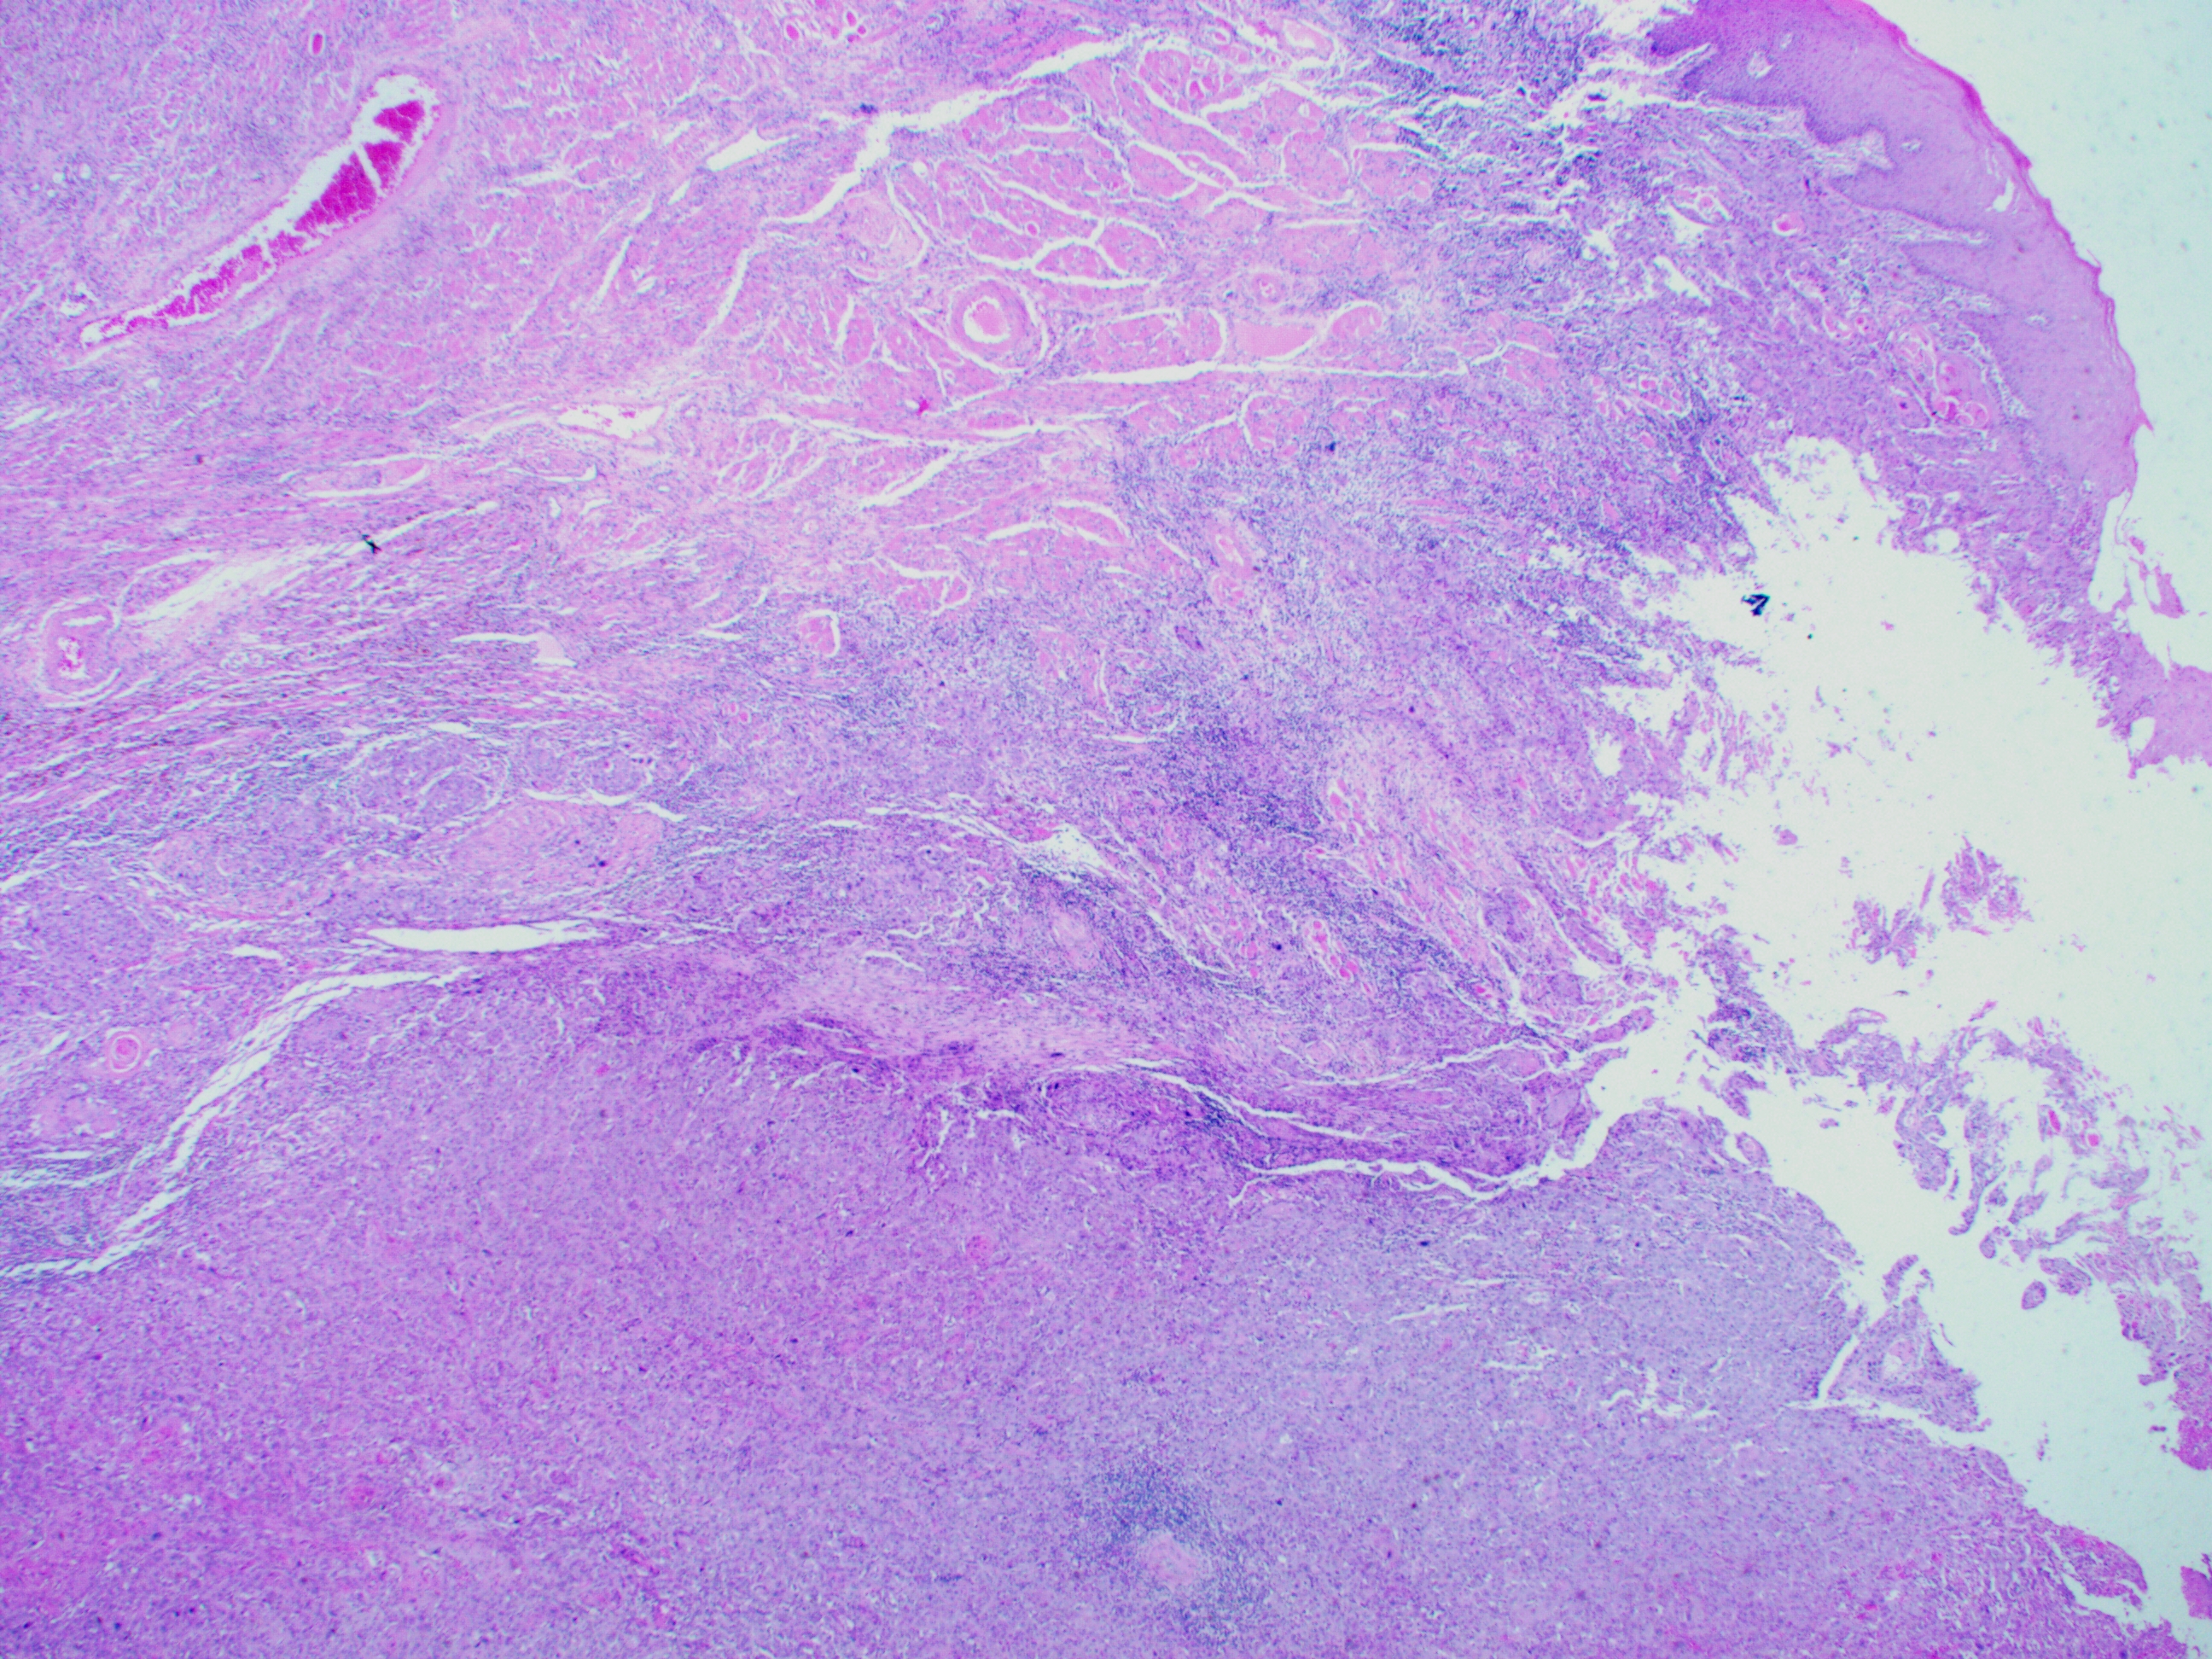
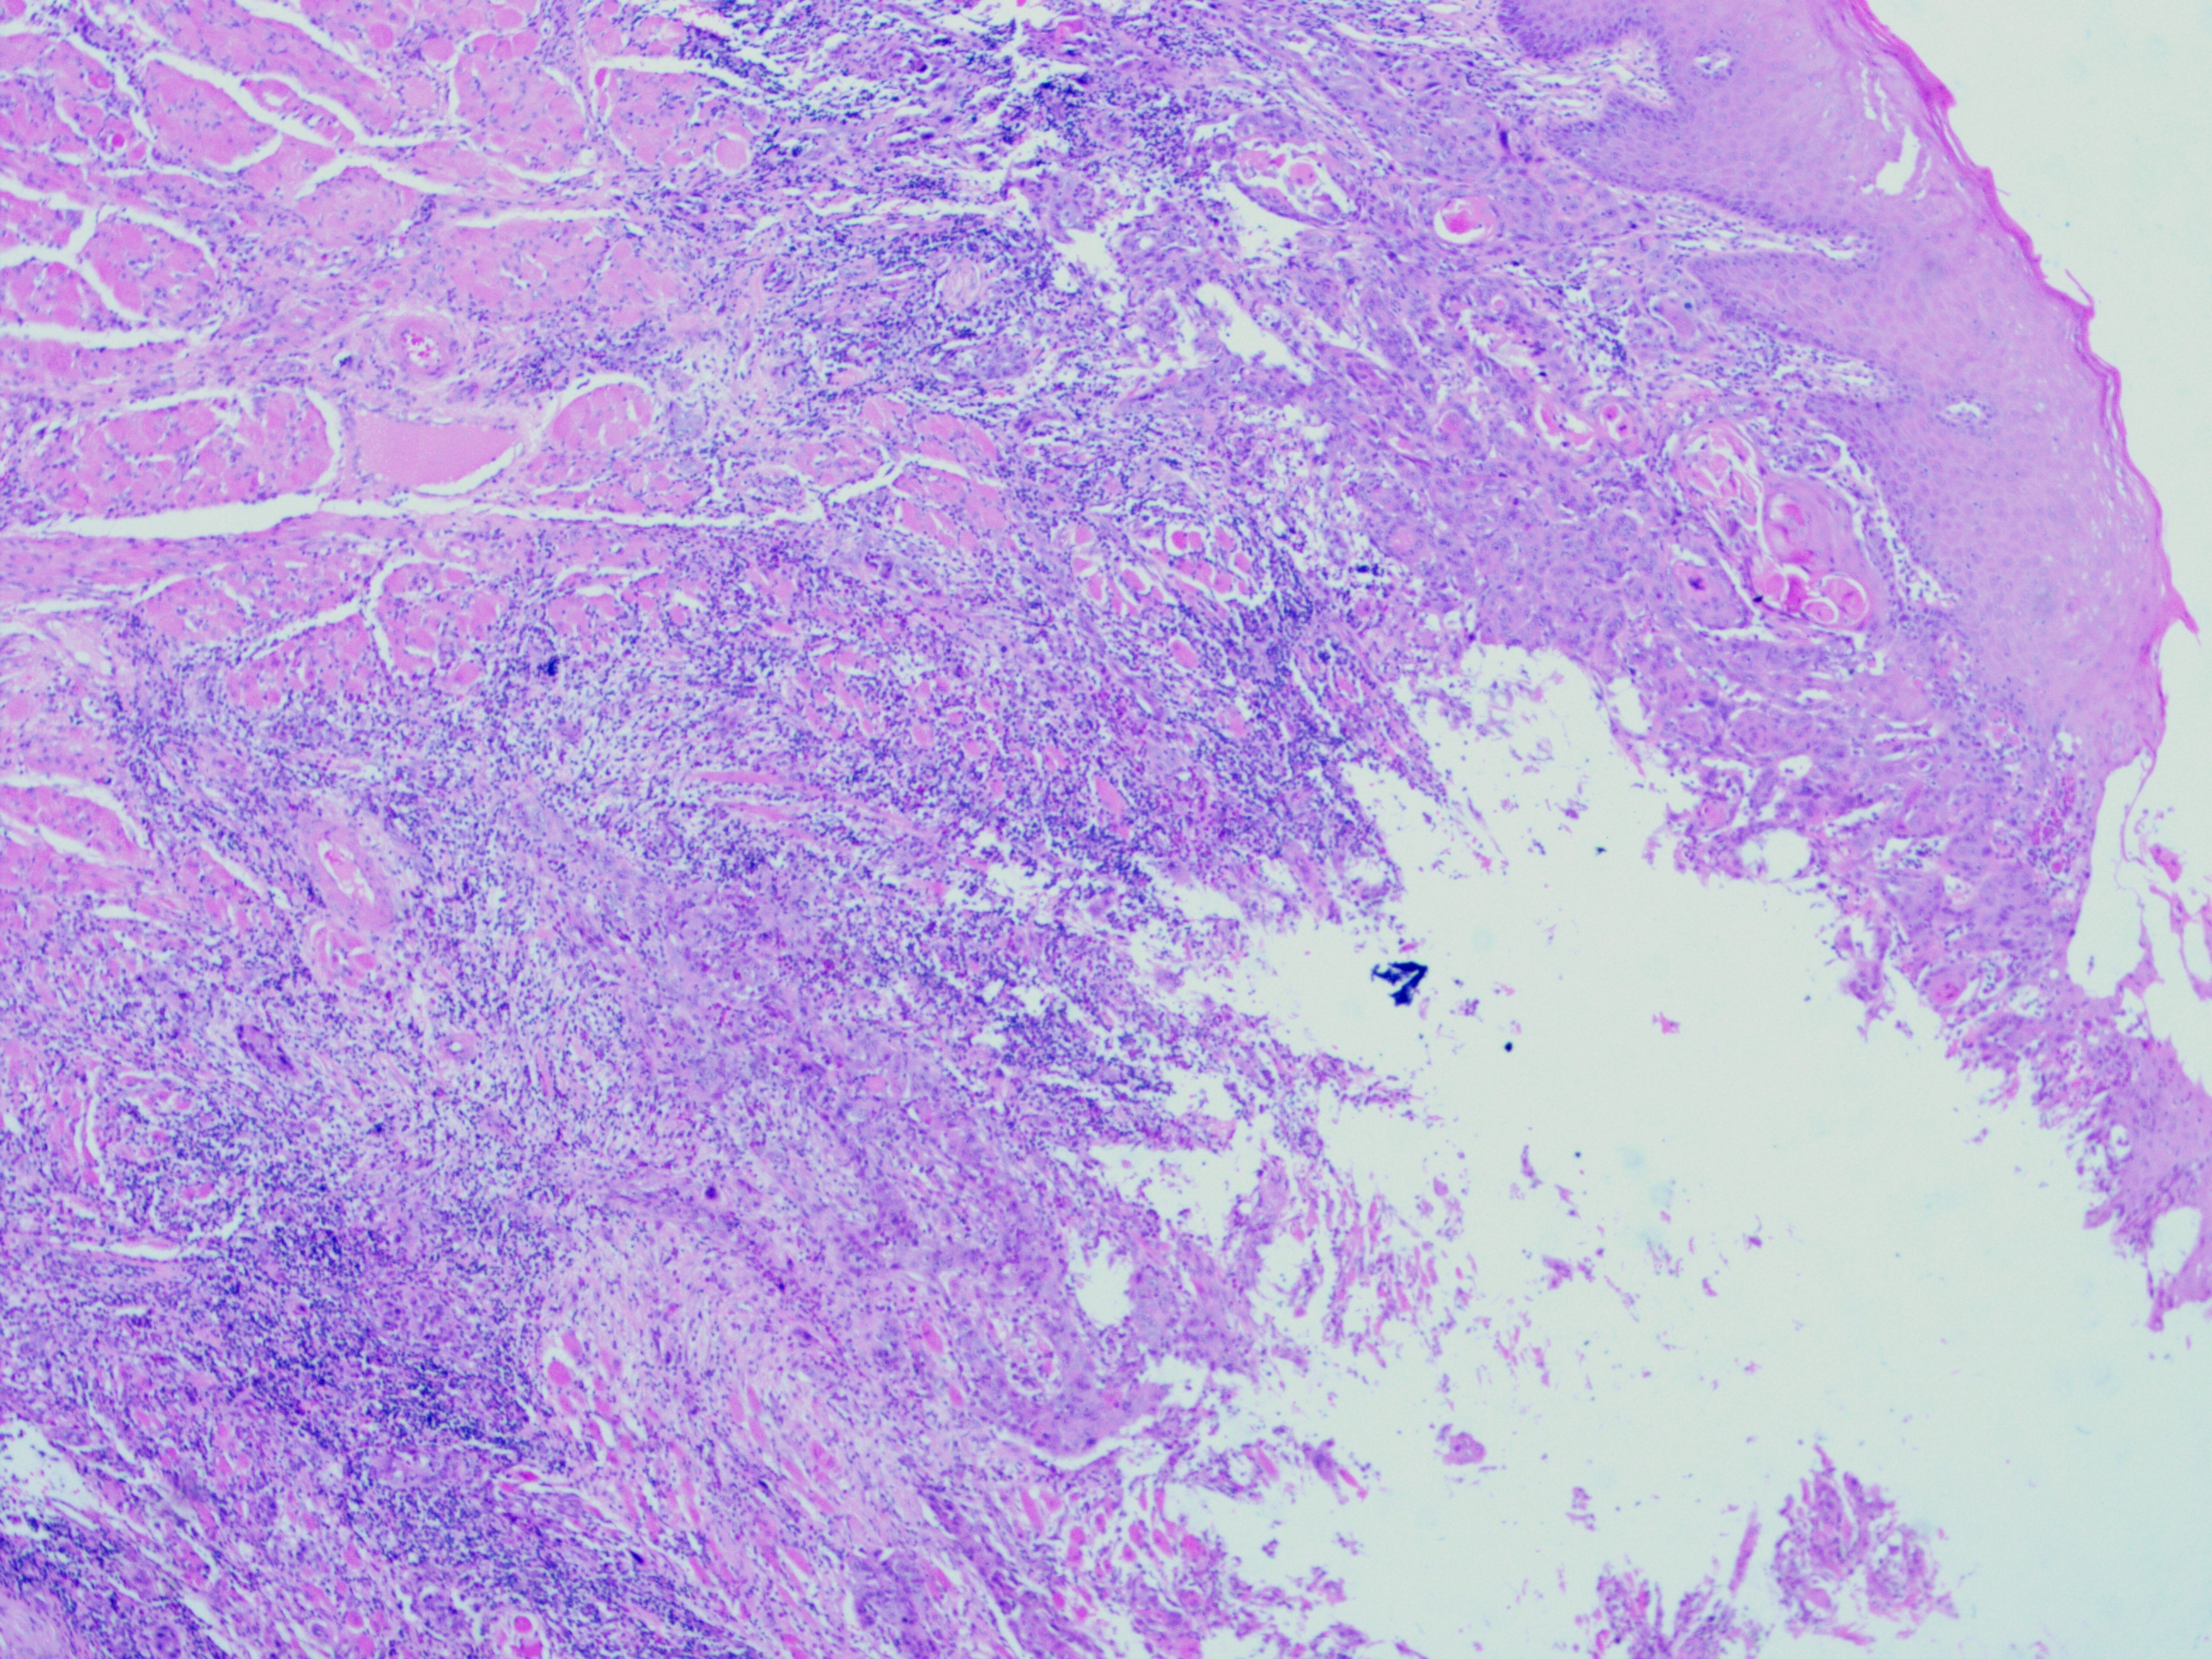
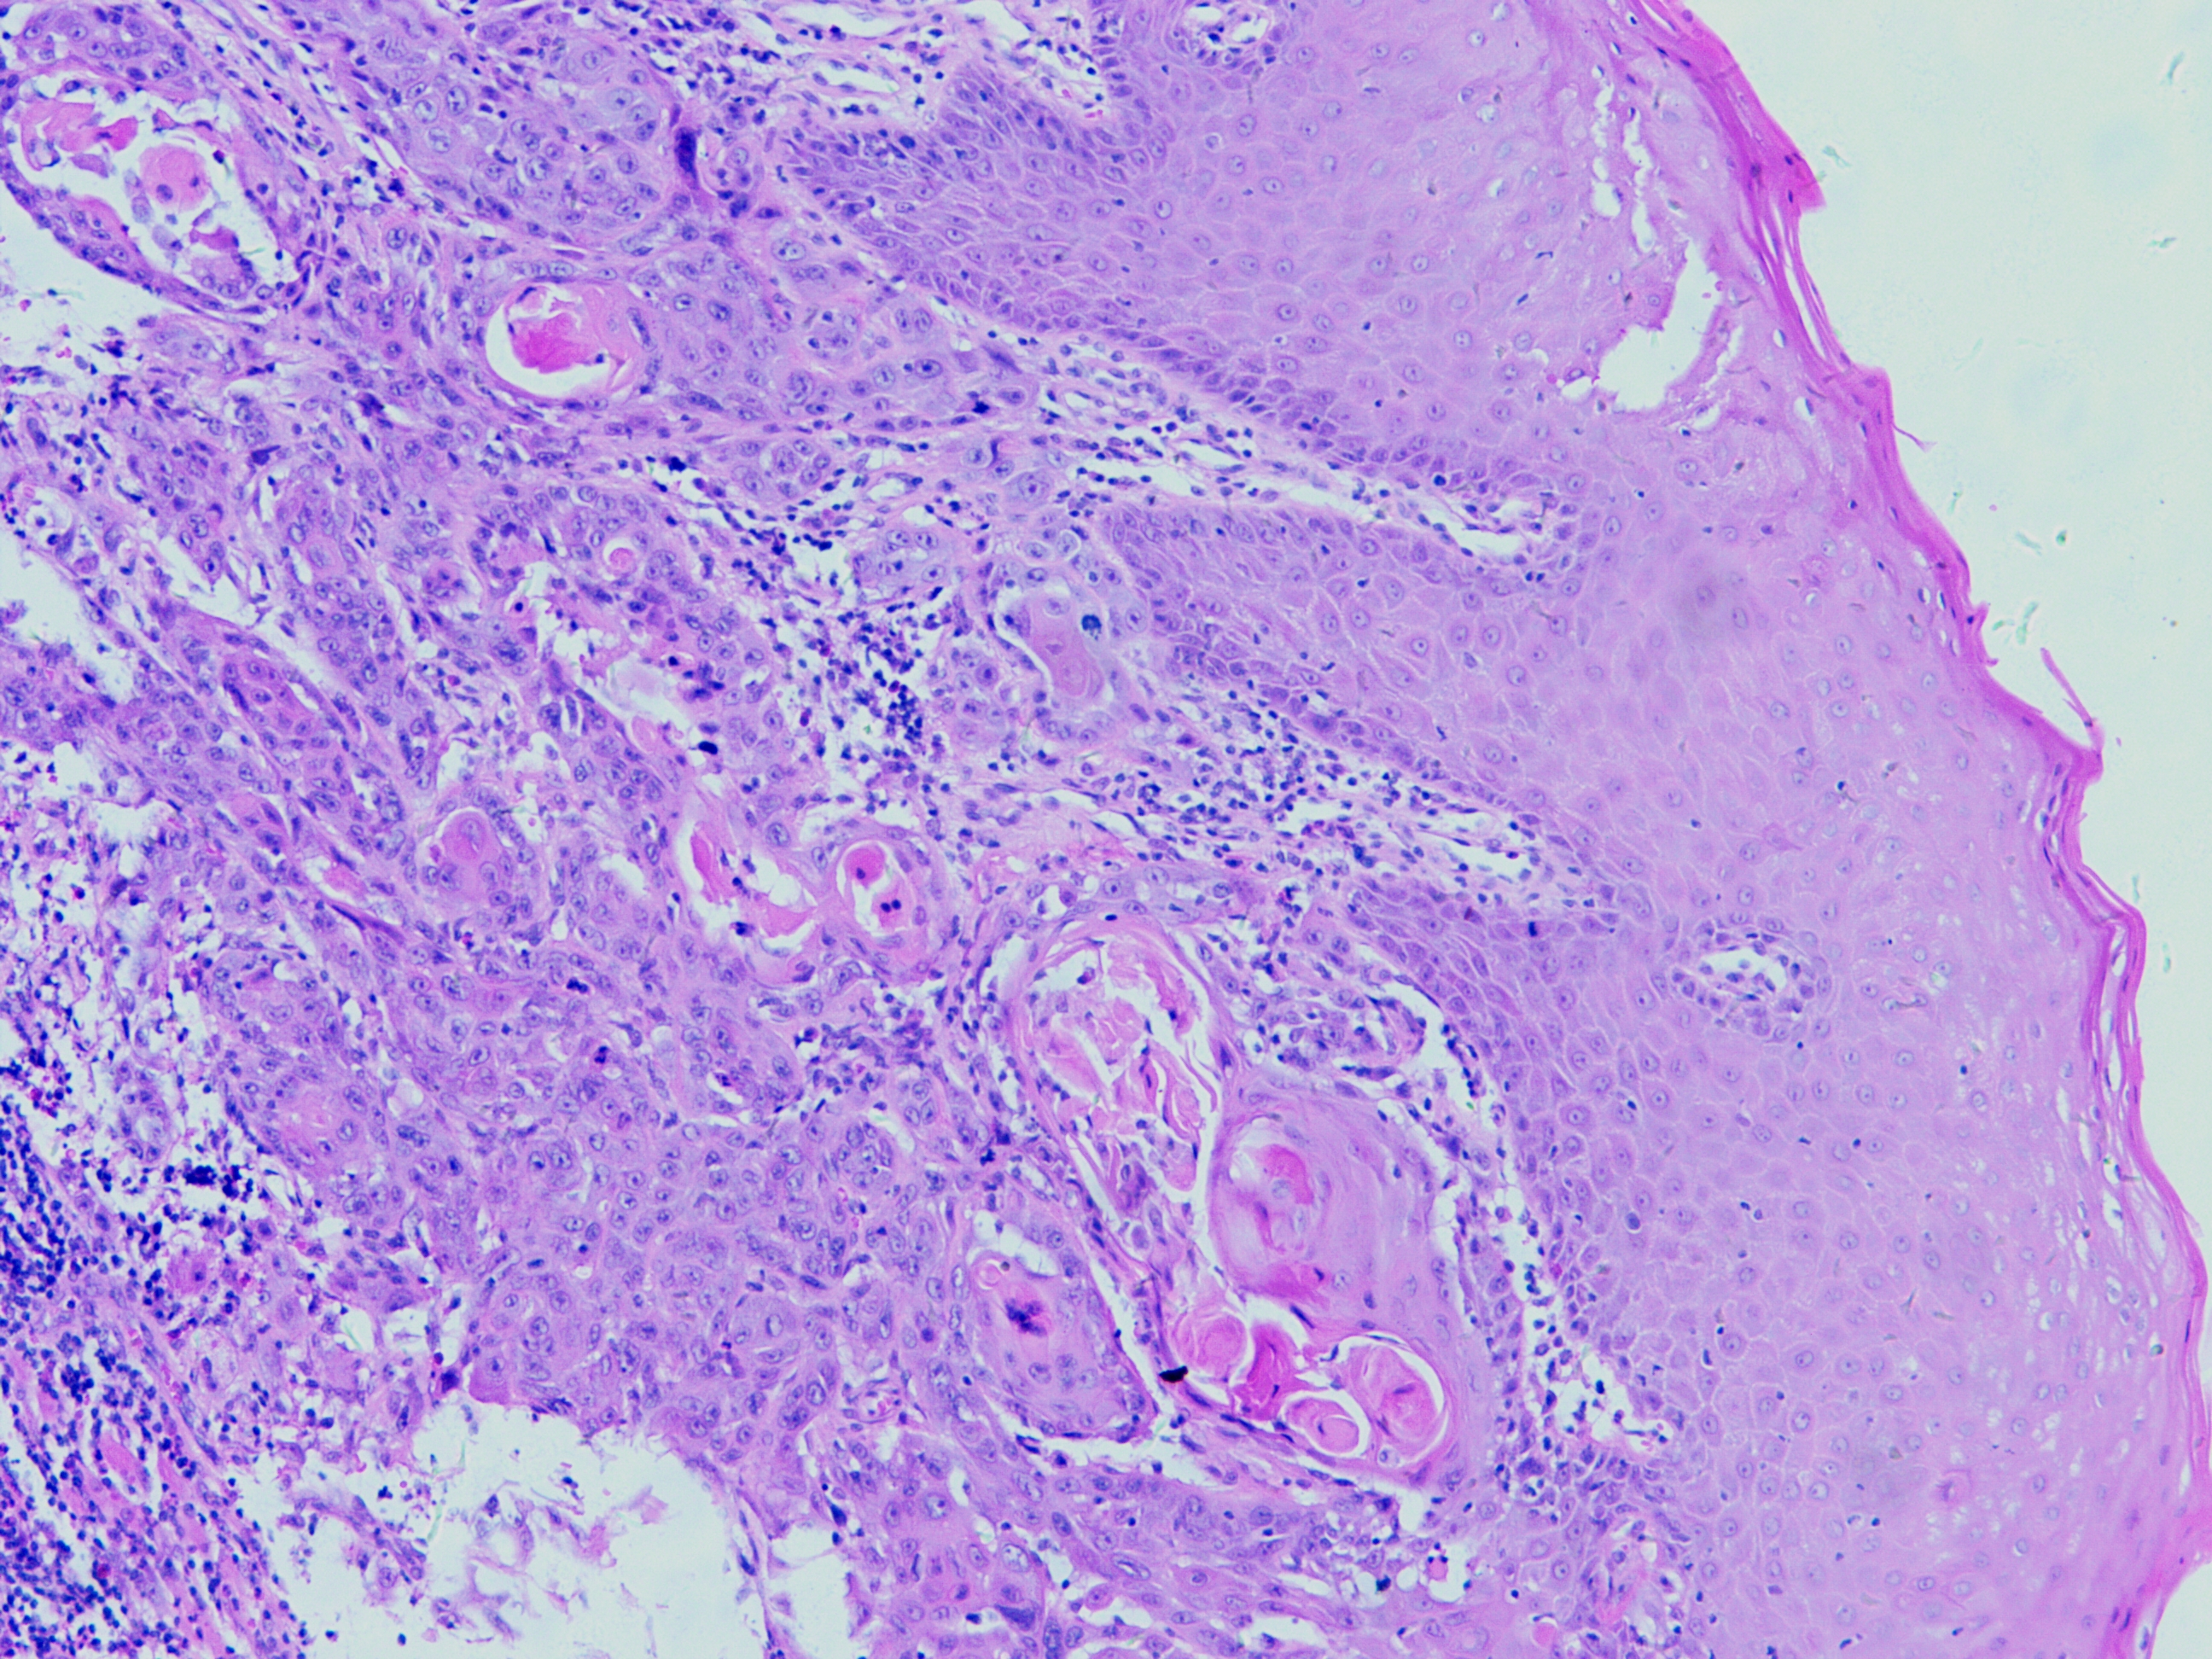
Histology of a lesion of the tongue (H&E). The pathologist photographed the tumor at ×20, ×40 and ×100, in that order.
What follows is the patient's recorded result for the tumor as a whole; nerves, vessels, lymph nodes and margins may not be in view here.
The tumor was diagnosed as squamous cell carcinoma (SCC). The record also documents lymph node metastasis. The record shows no perineural invasion or vascular invasion. The record gives the resection margin as clear of tumor.